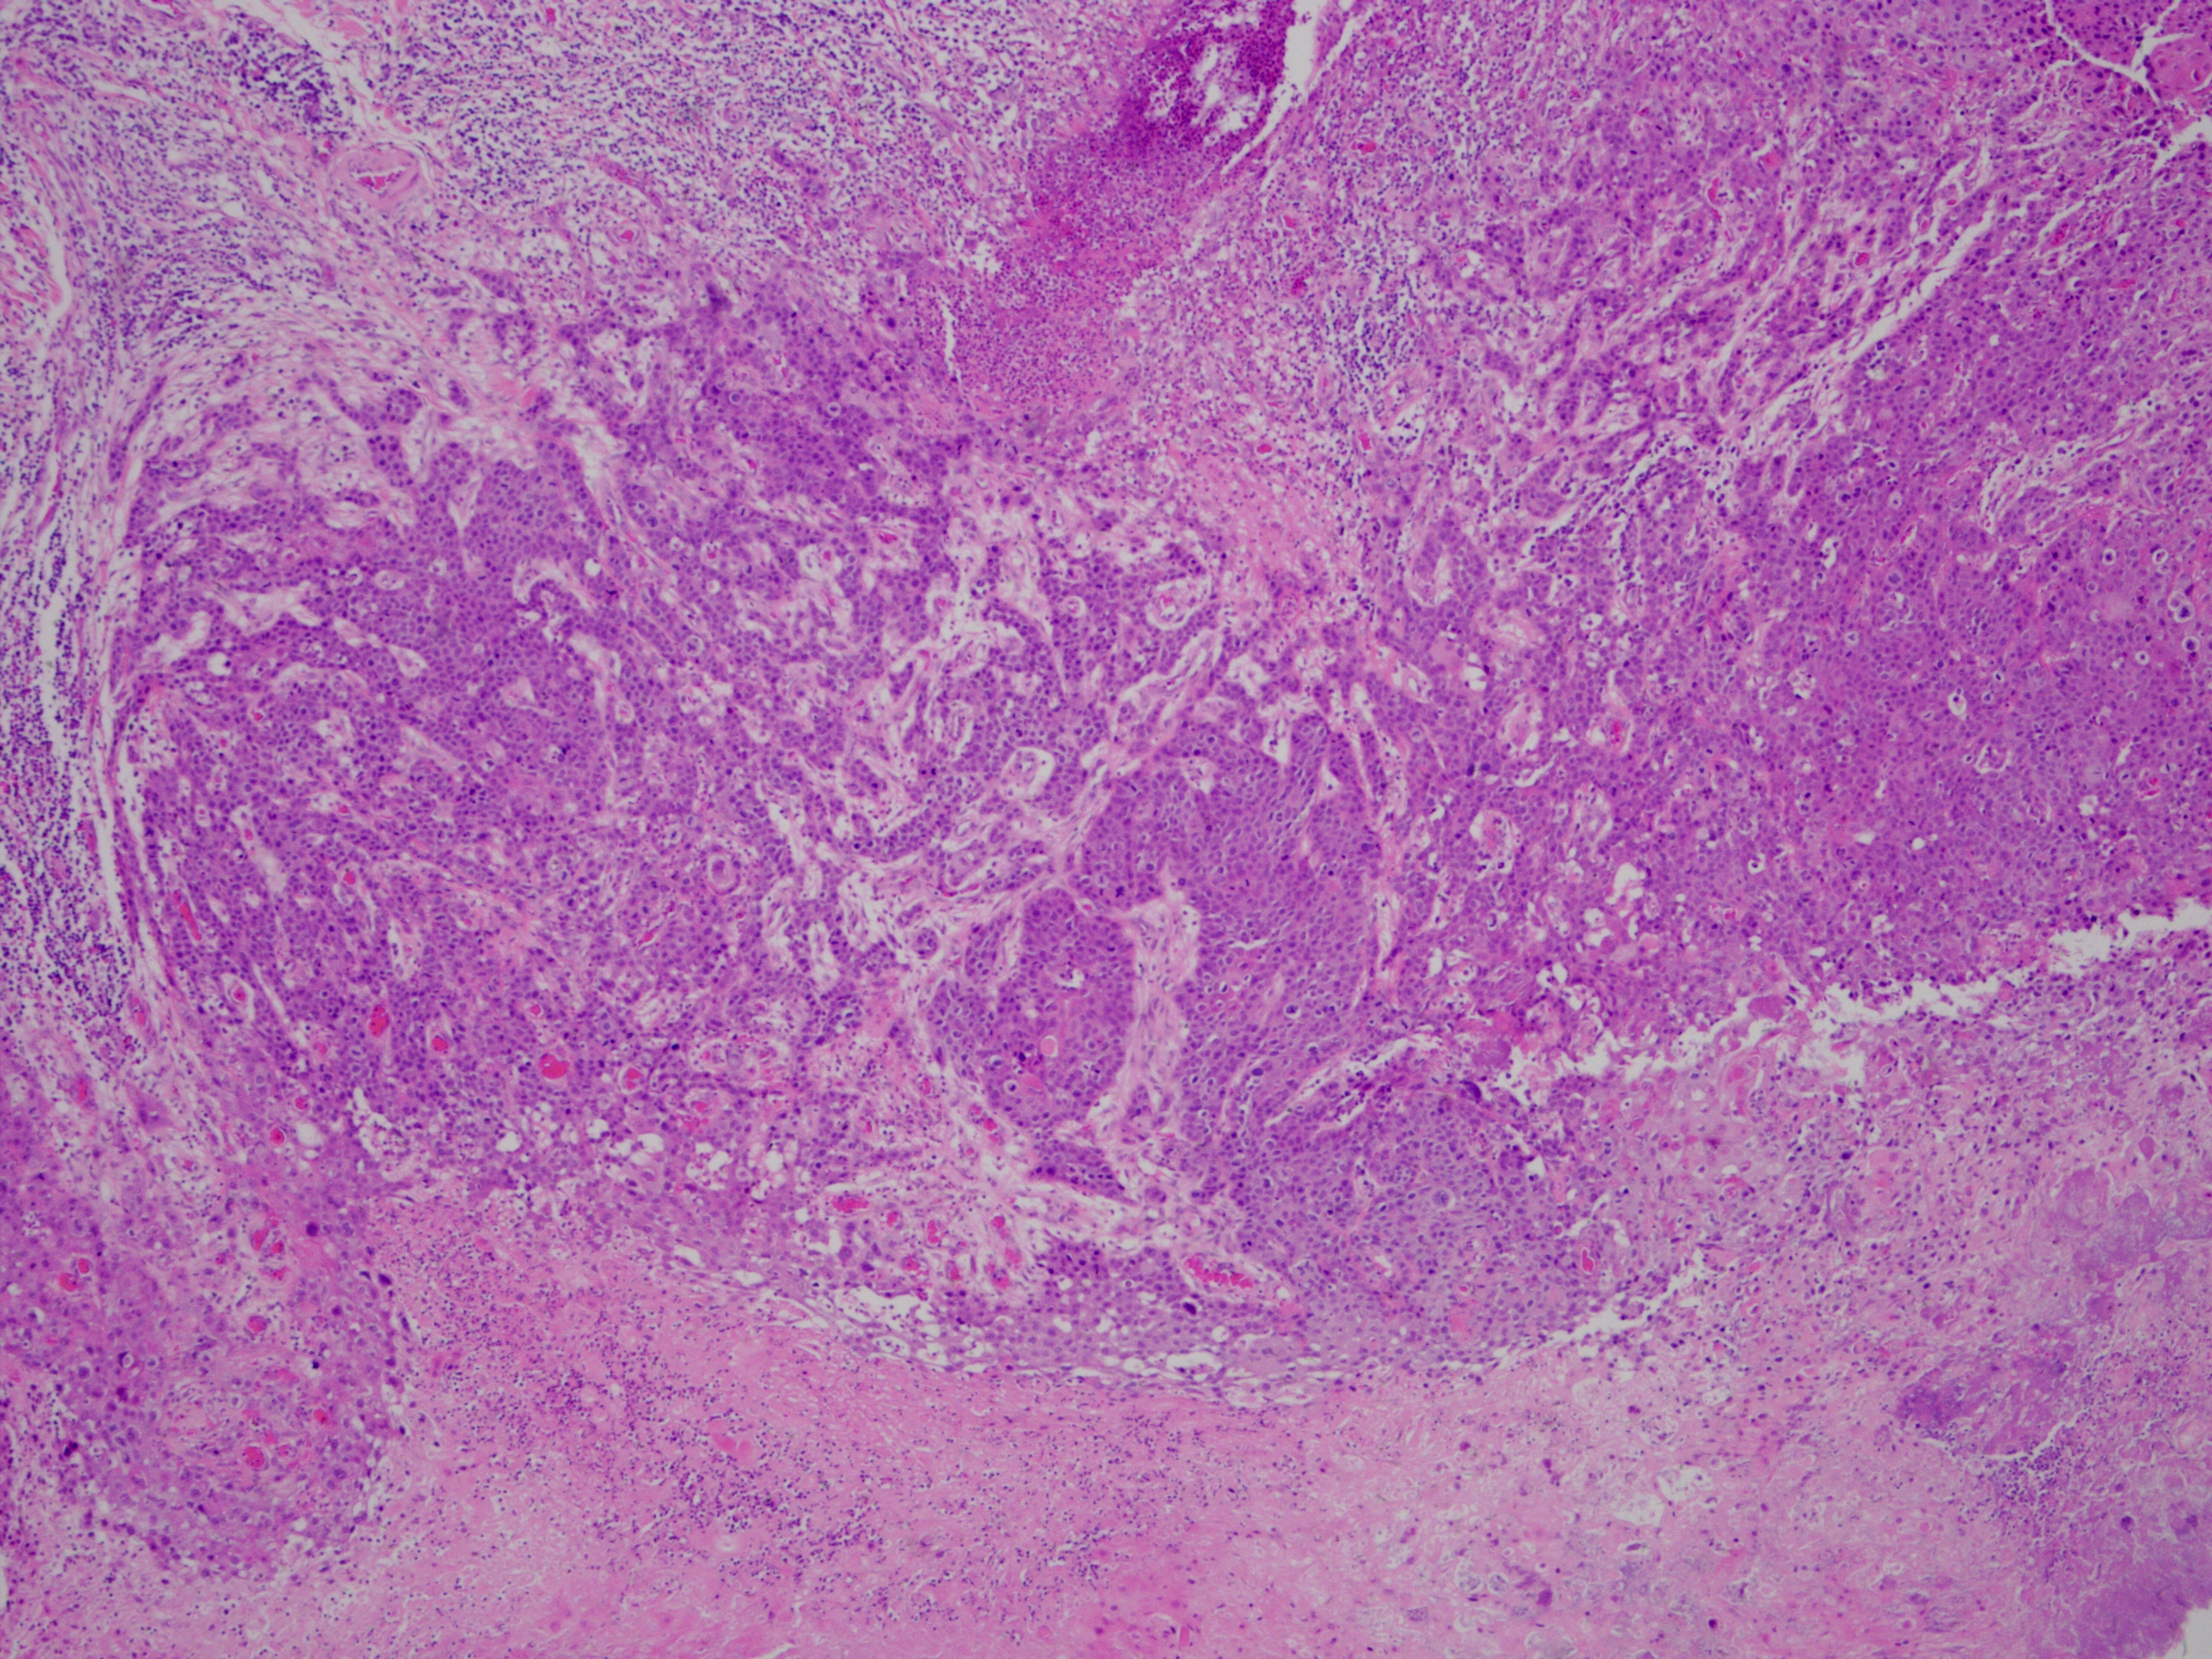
Image 1: H&E stain, 4x objective.
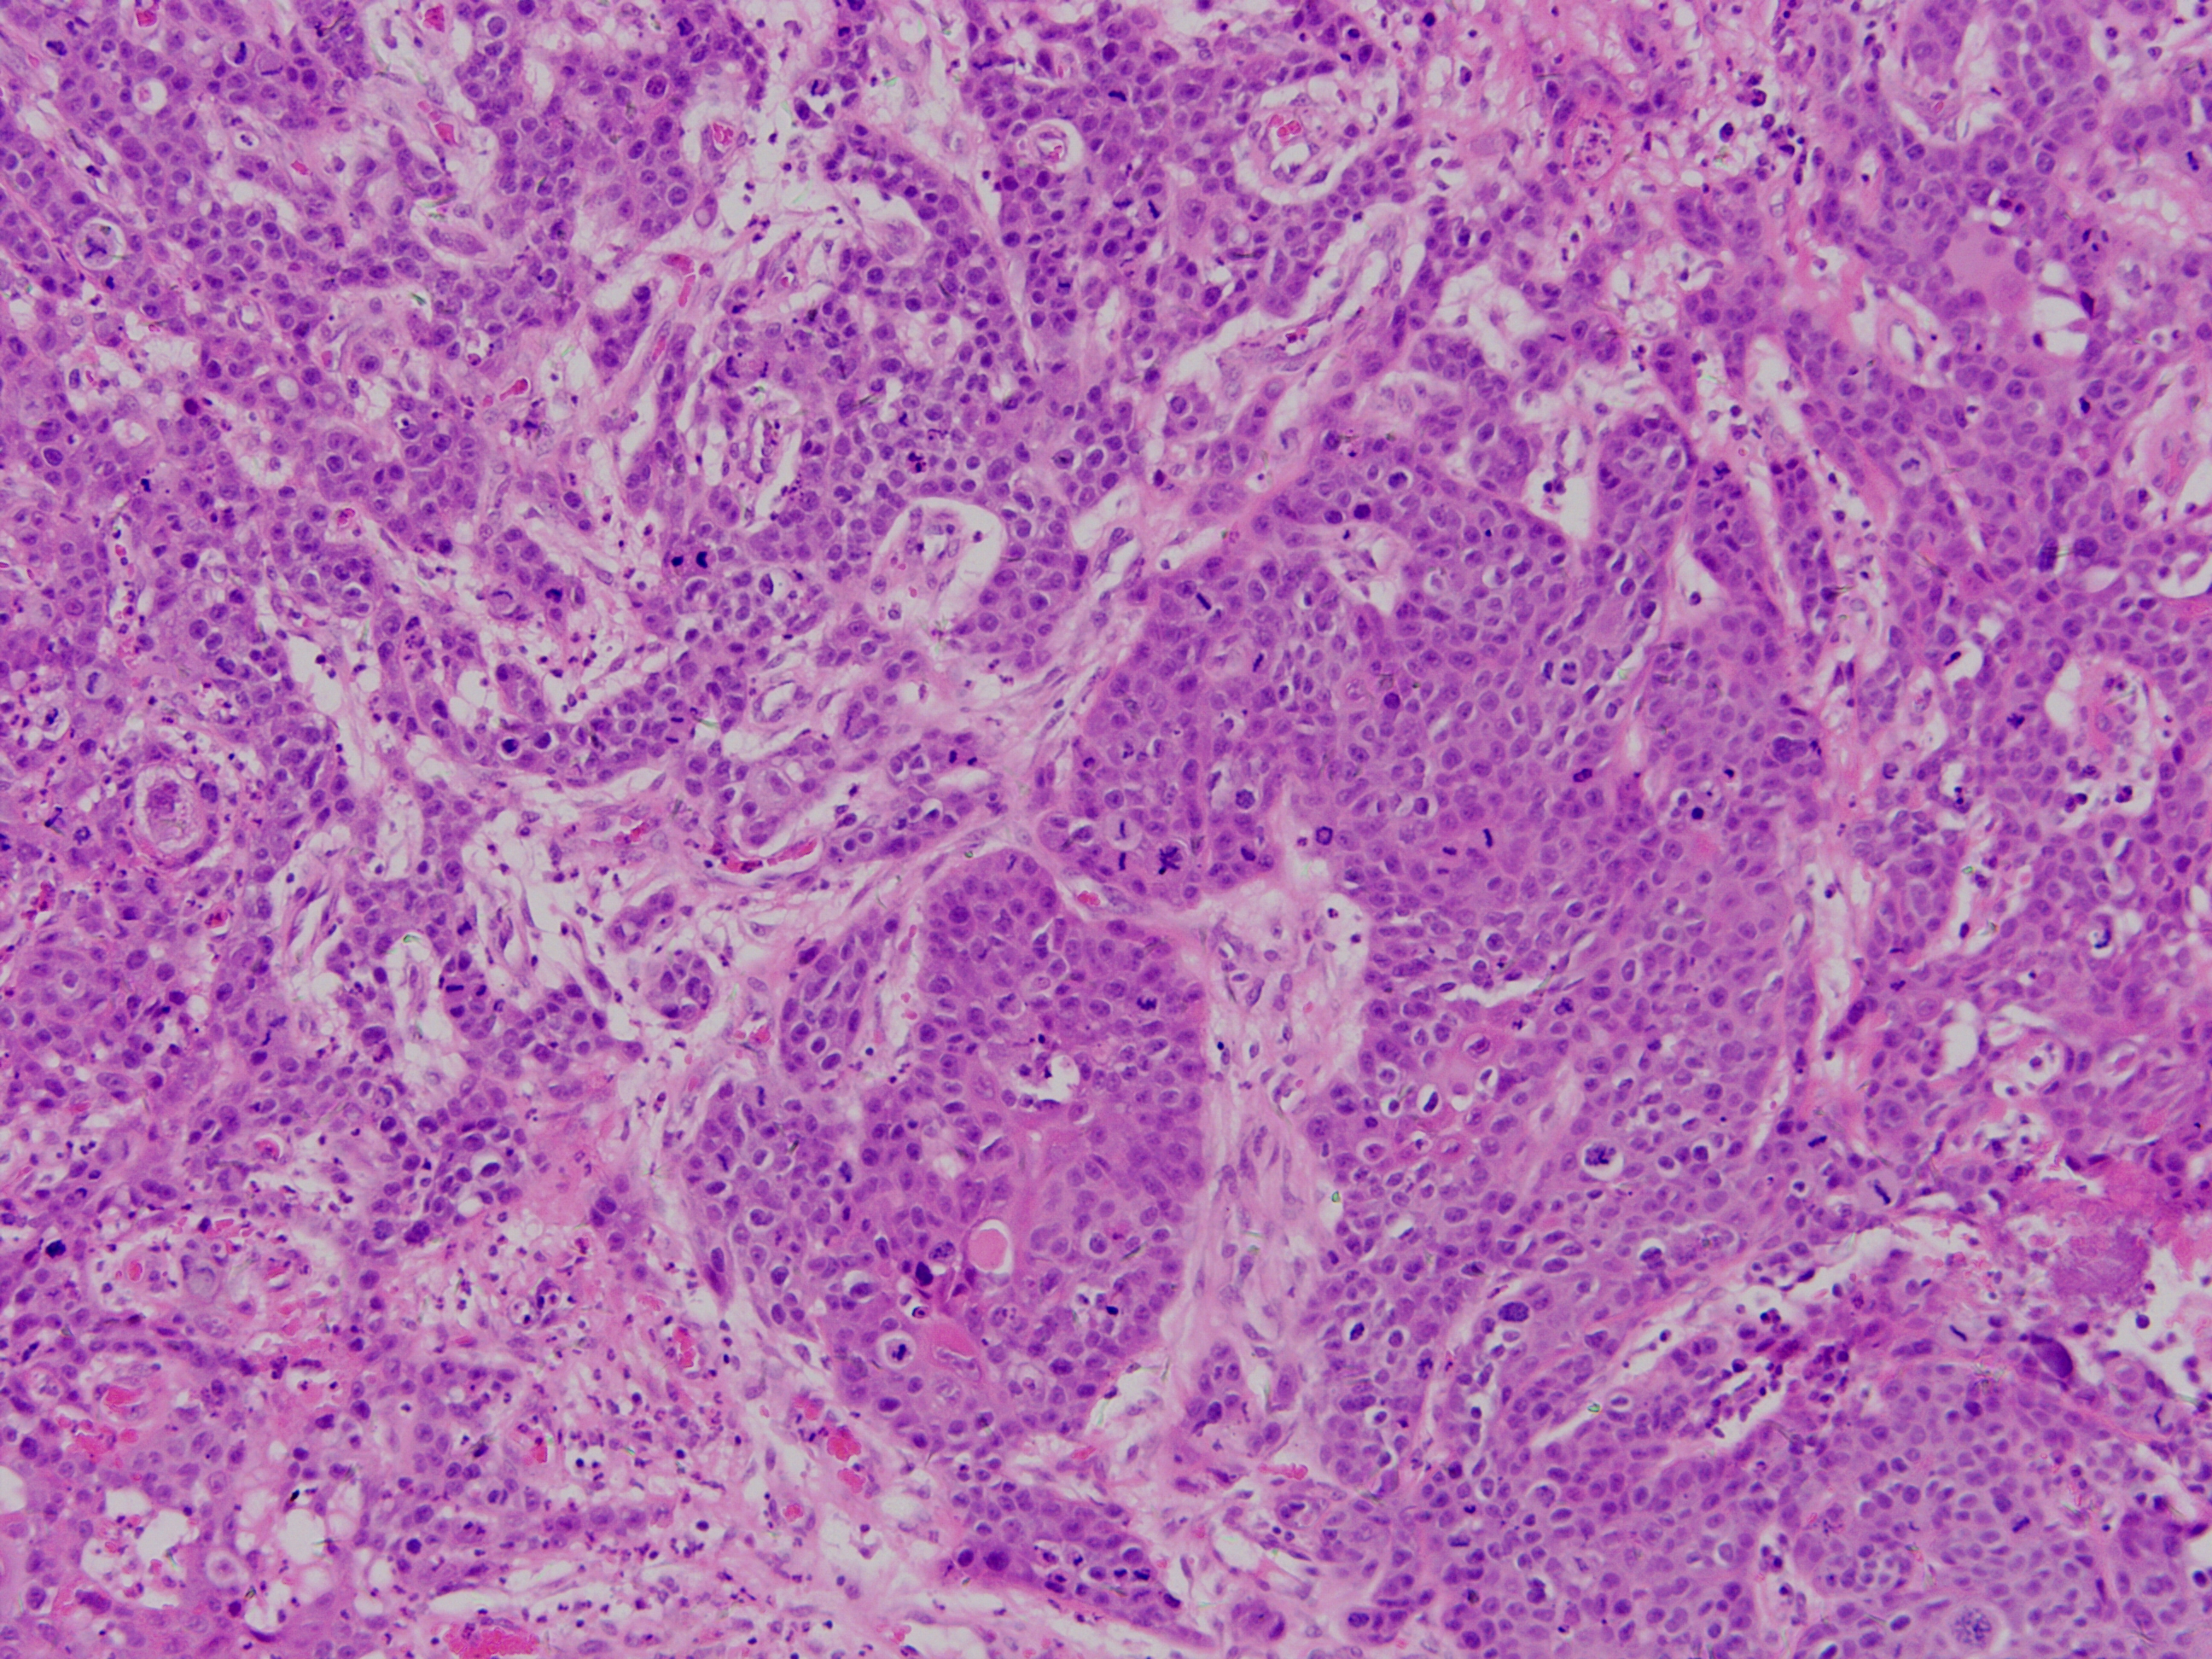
Image 2: H&E stain, 10x objective.
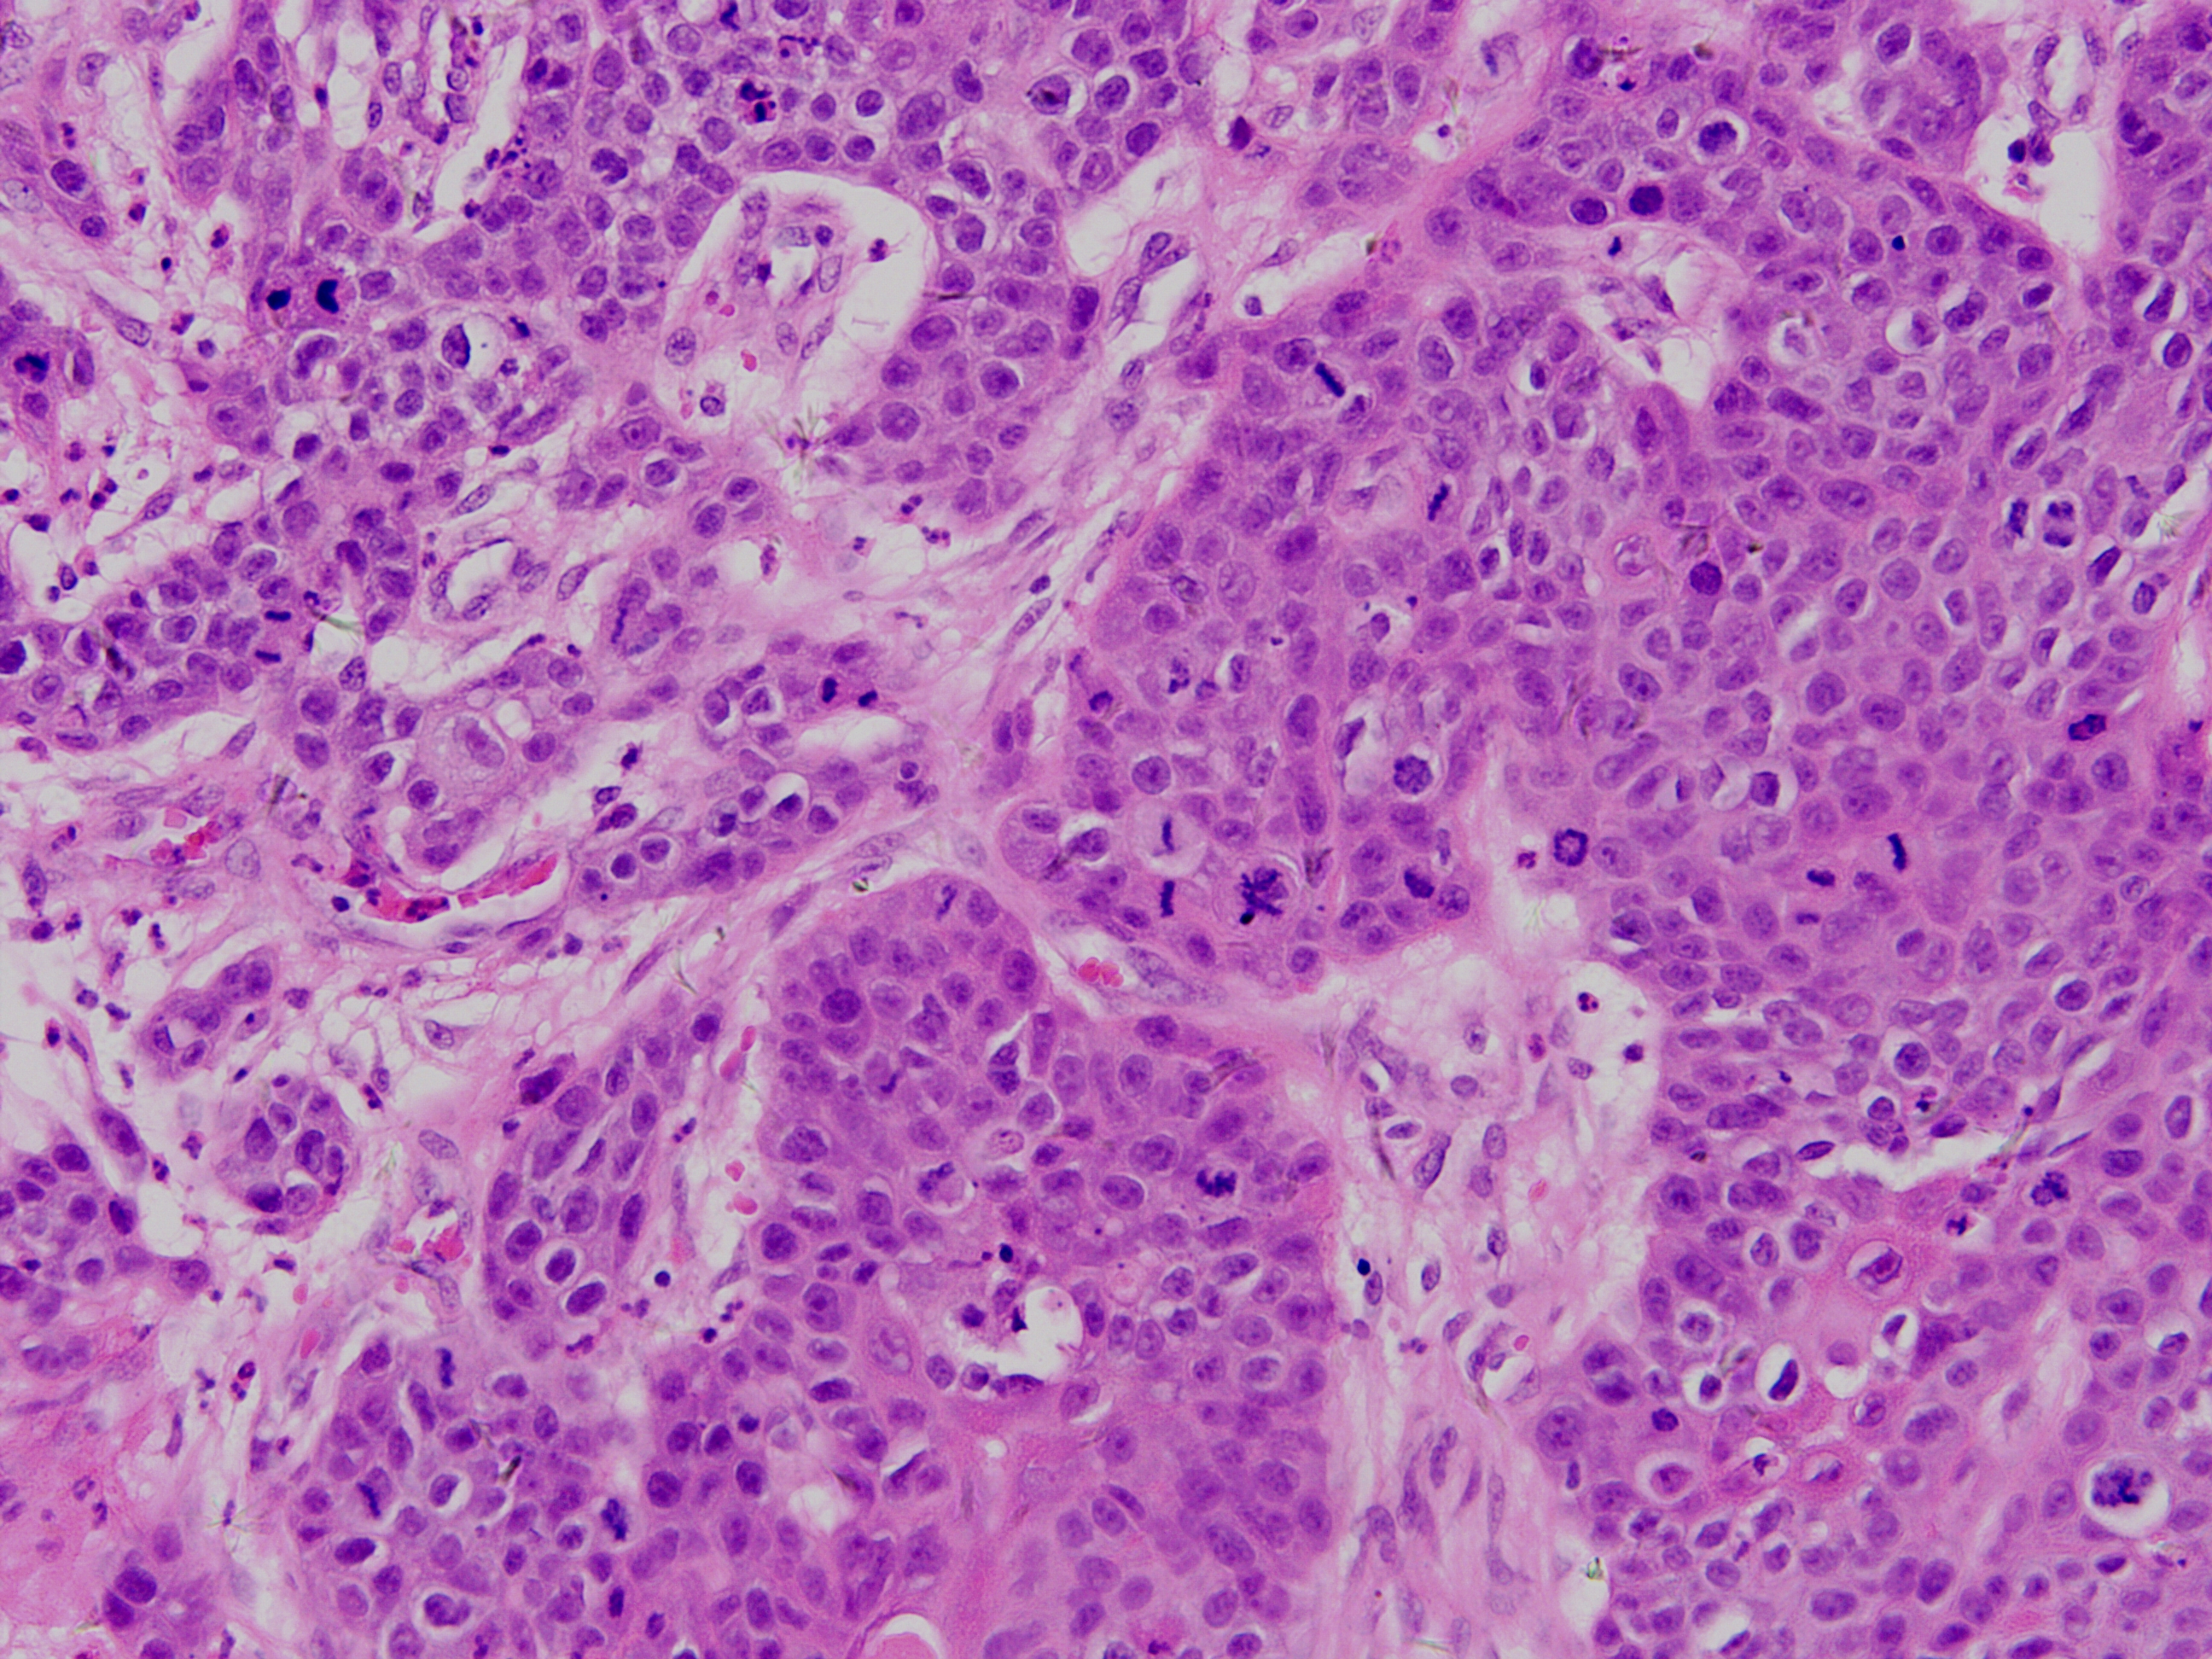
Image 3: H&E stain, 20x objective.
H&E section from the inner cheek showing the center of the lesion.
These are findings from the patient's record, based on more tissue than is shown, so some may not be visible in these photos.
The patient's tumor was reported as moderately differentiated squamous cell carcinoma (G2). There is no record of perineural invasion or intravascular tumor emboli. The record gives the surgical margin as clear of tumor.